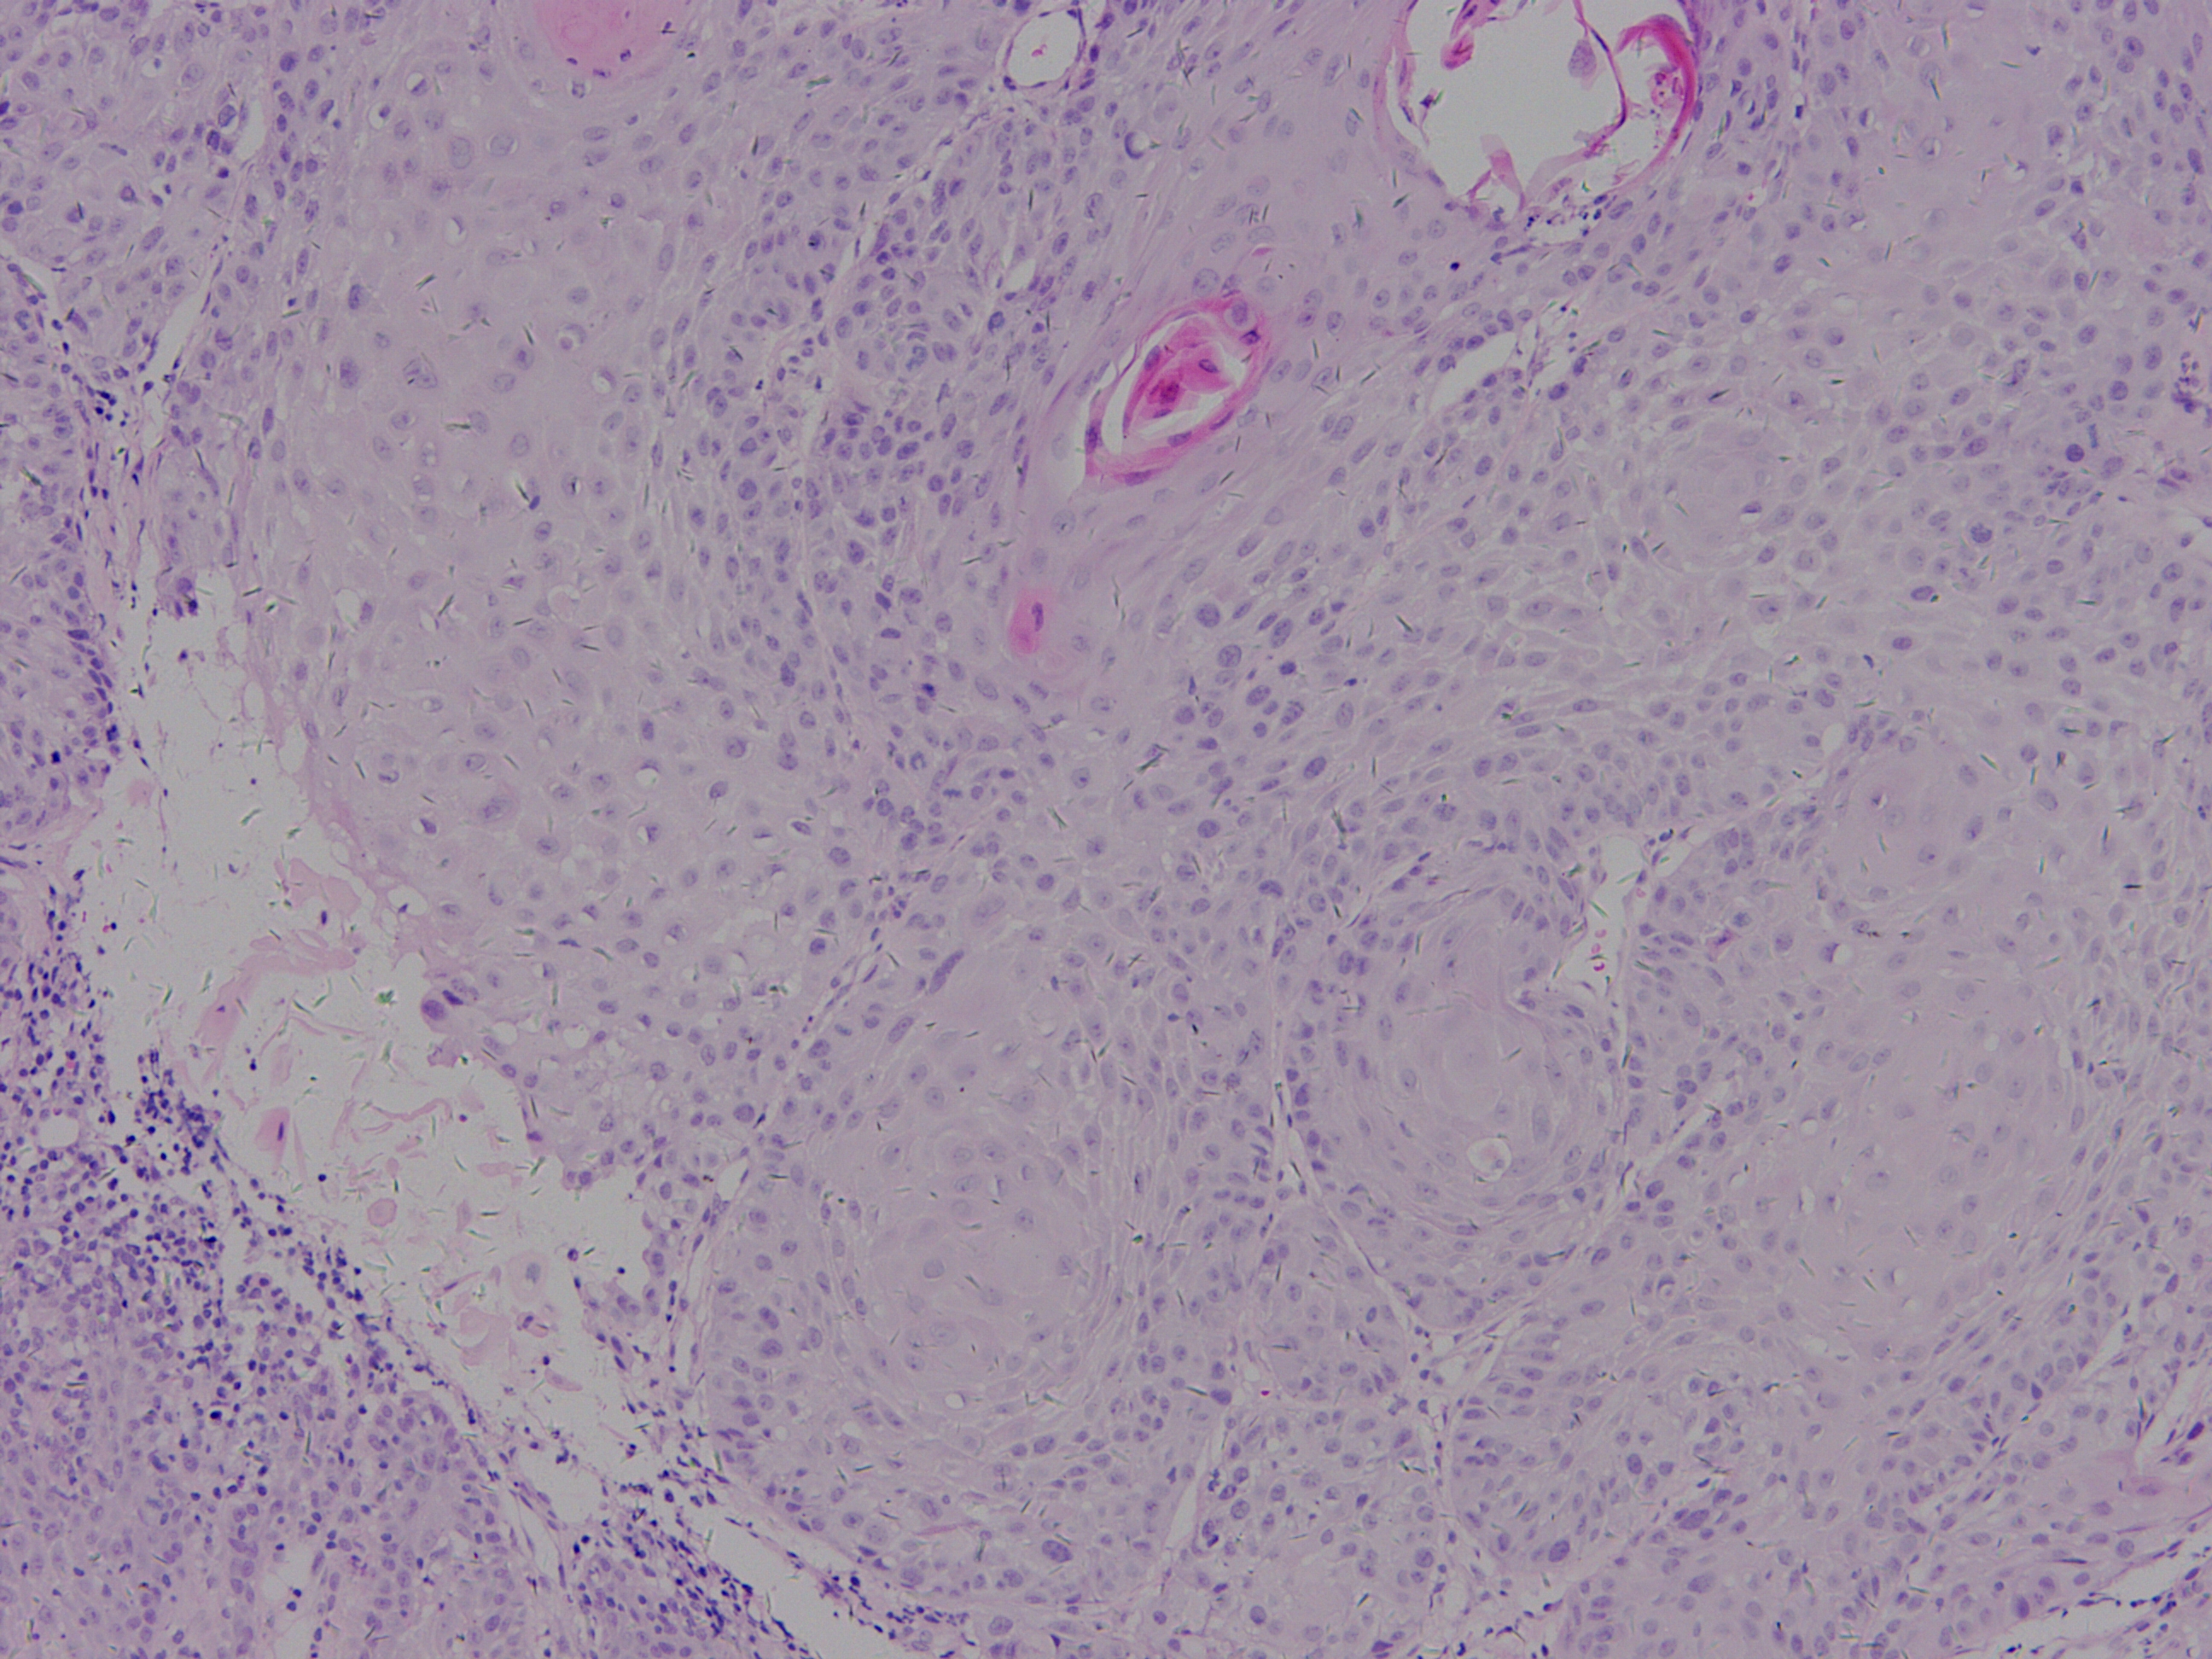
Above: ×100.
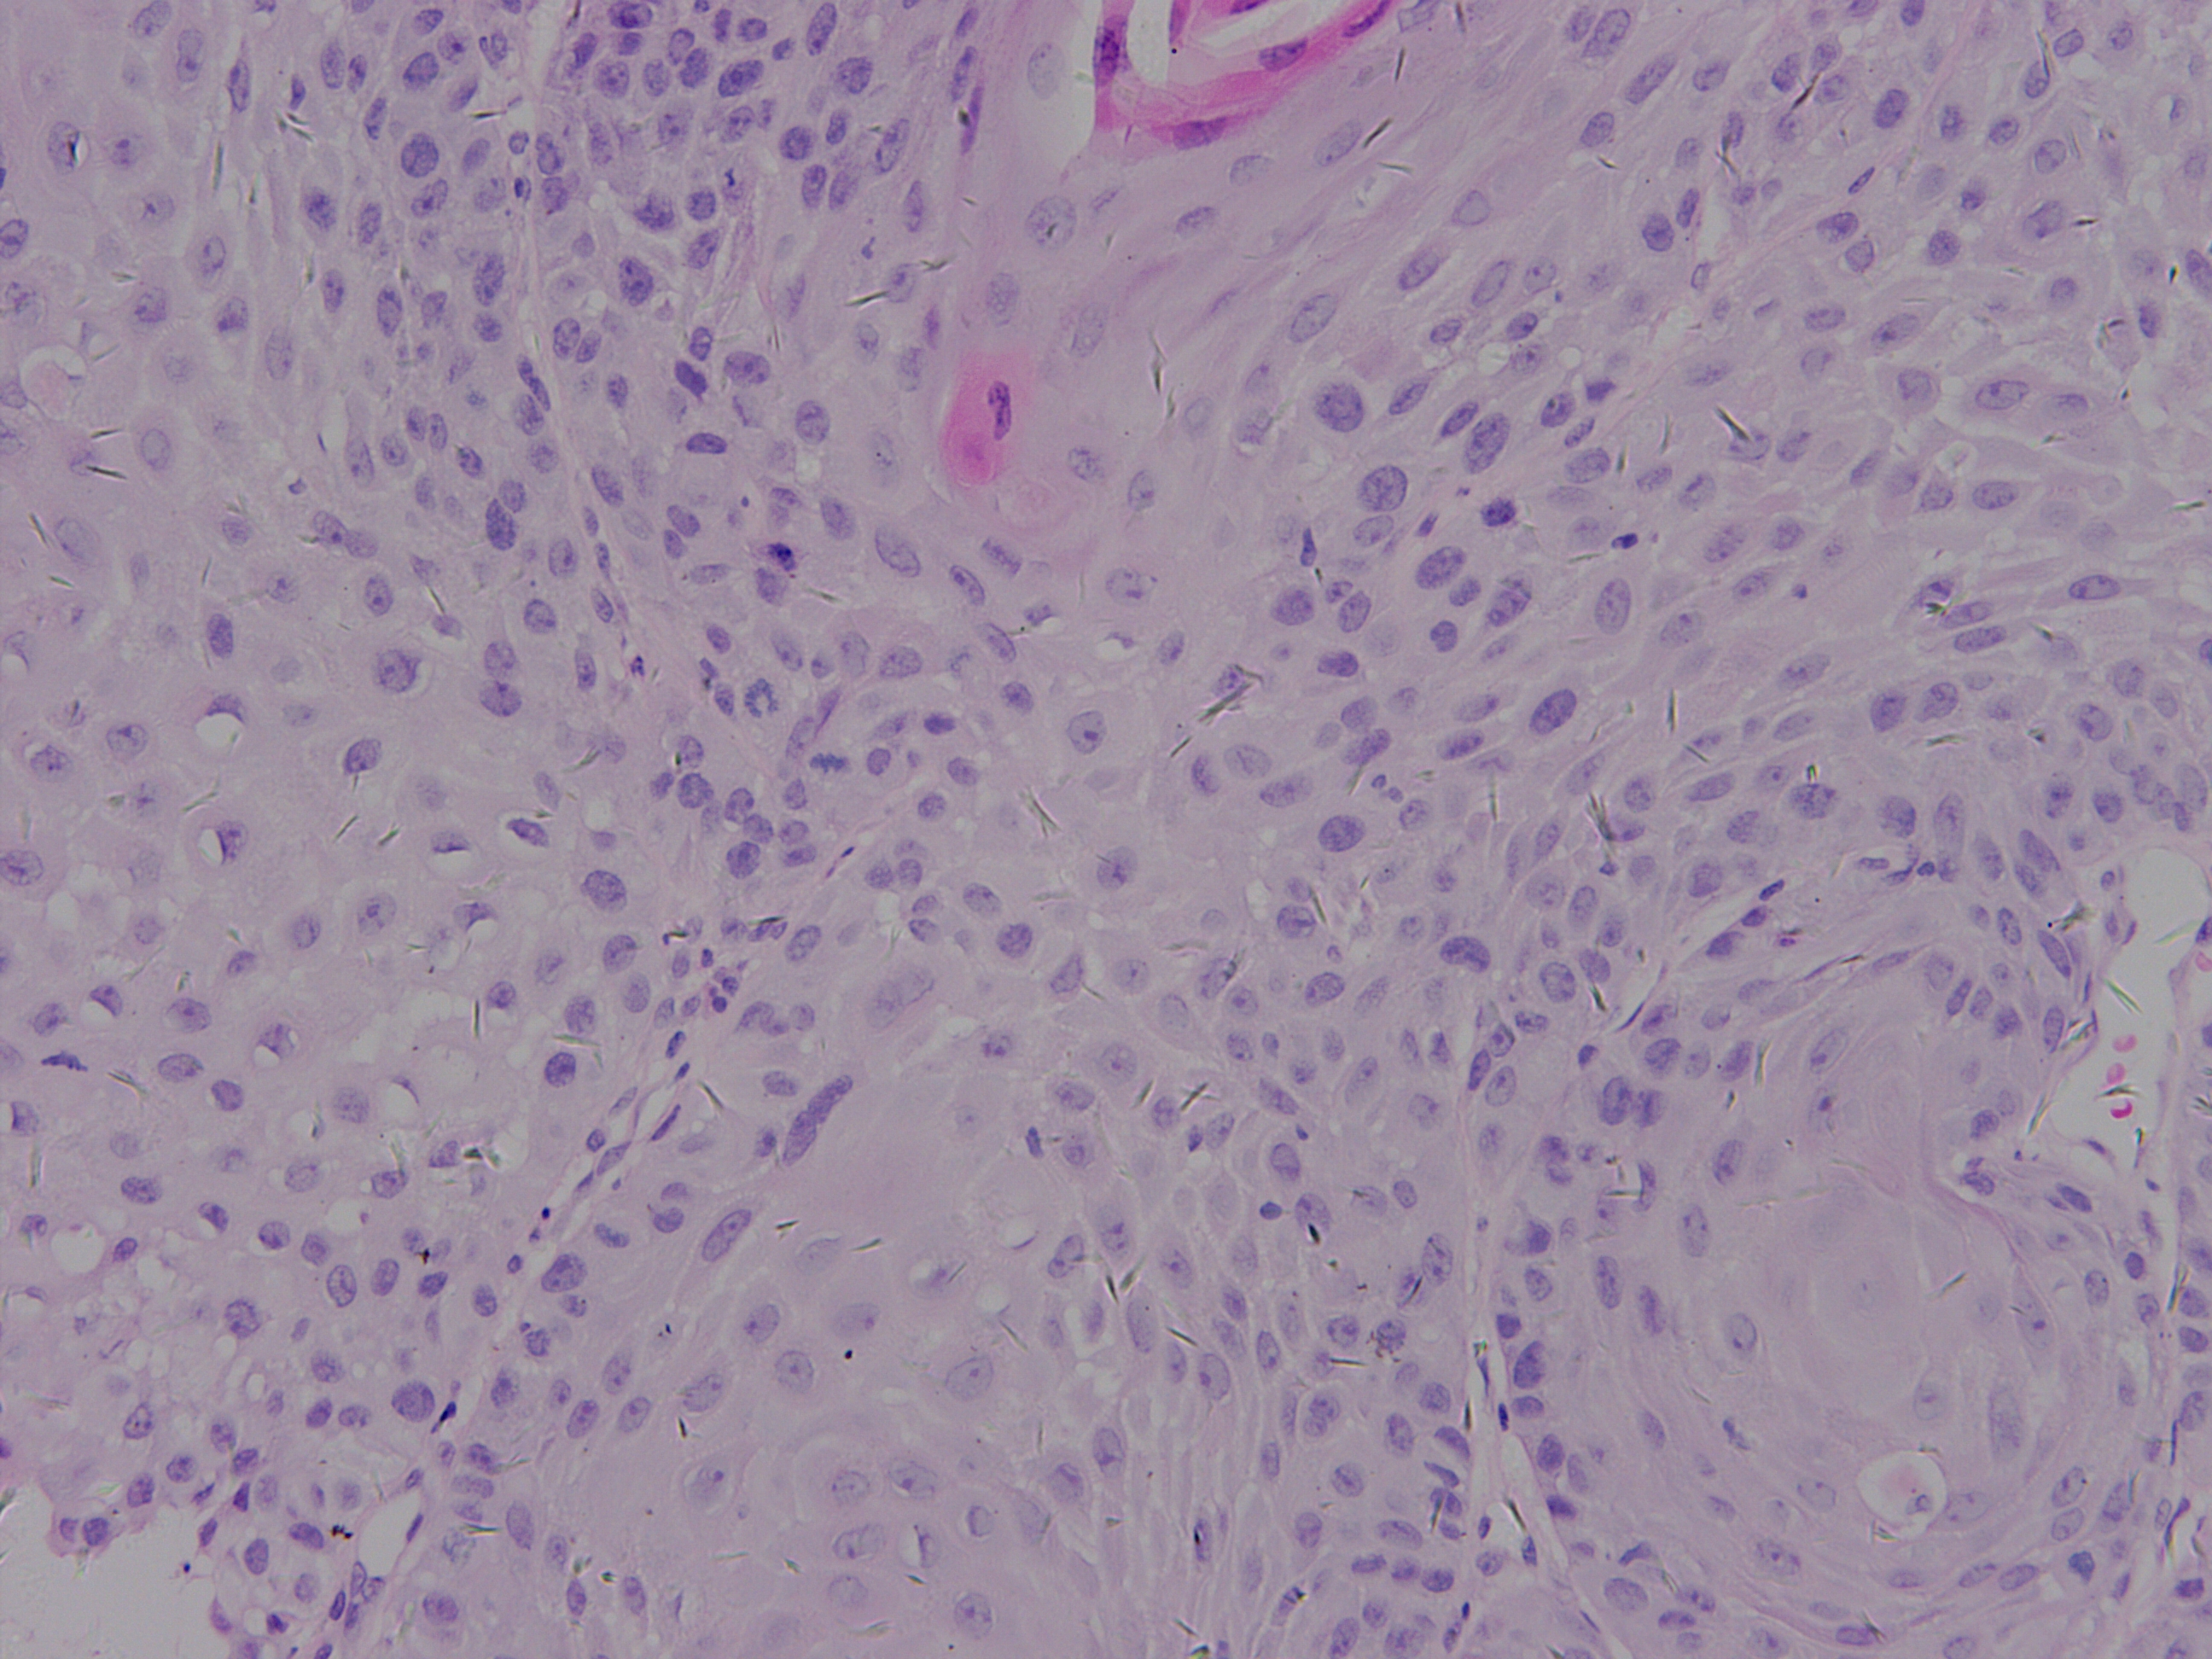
Above: ×200.
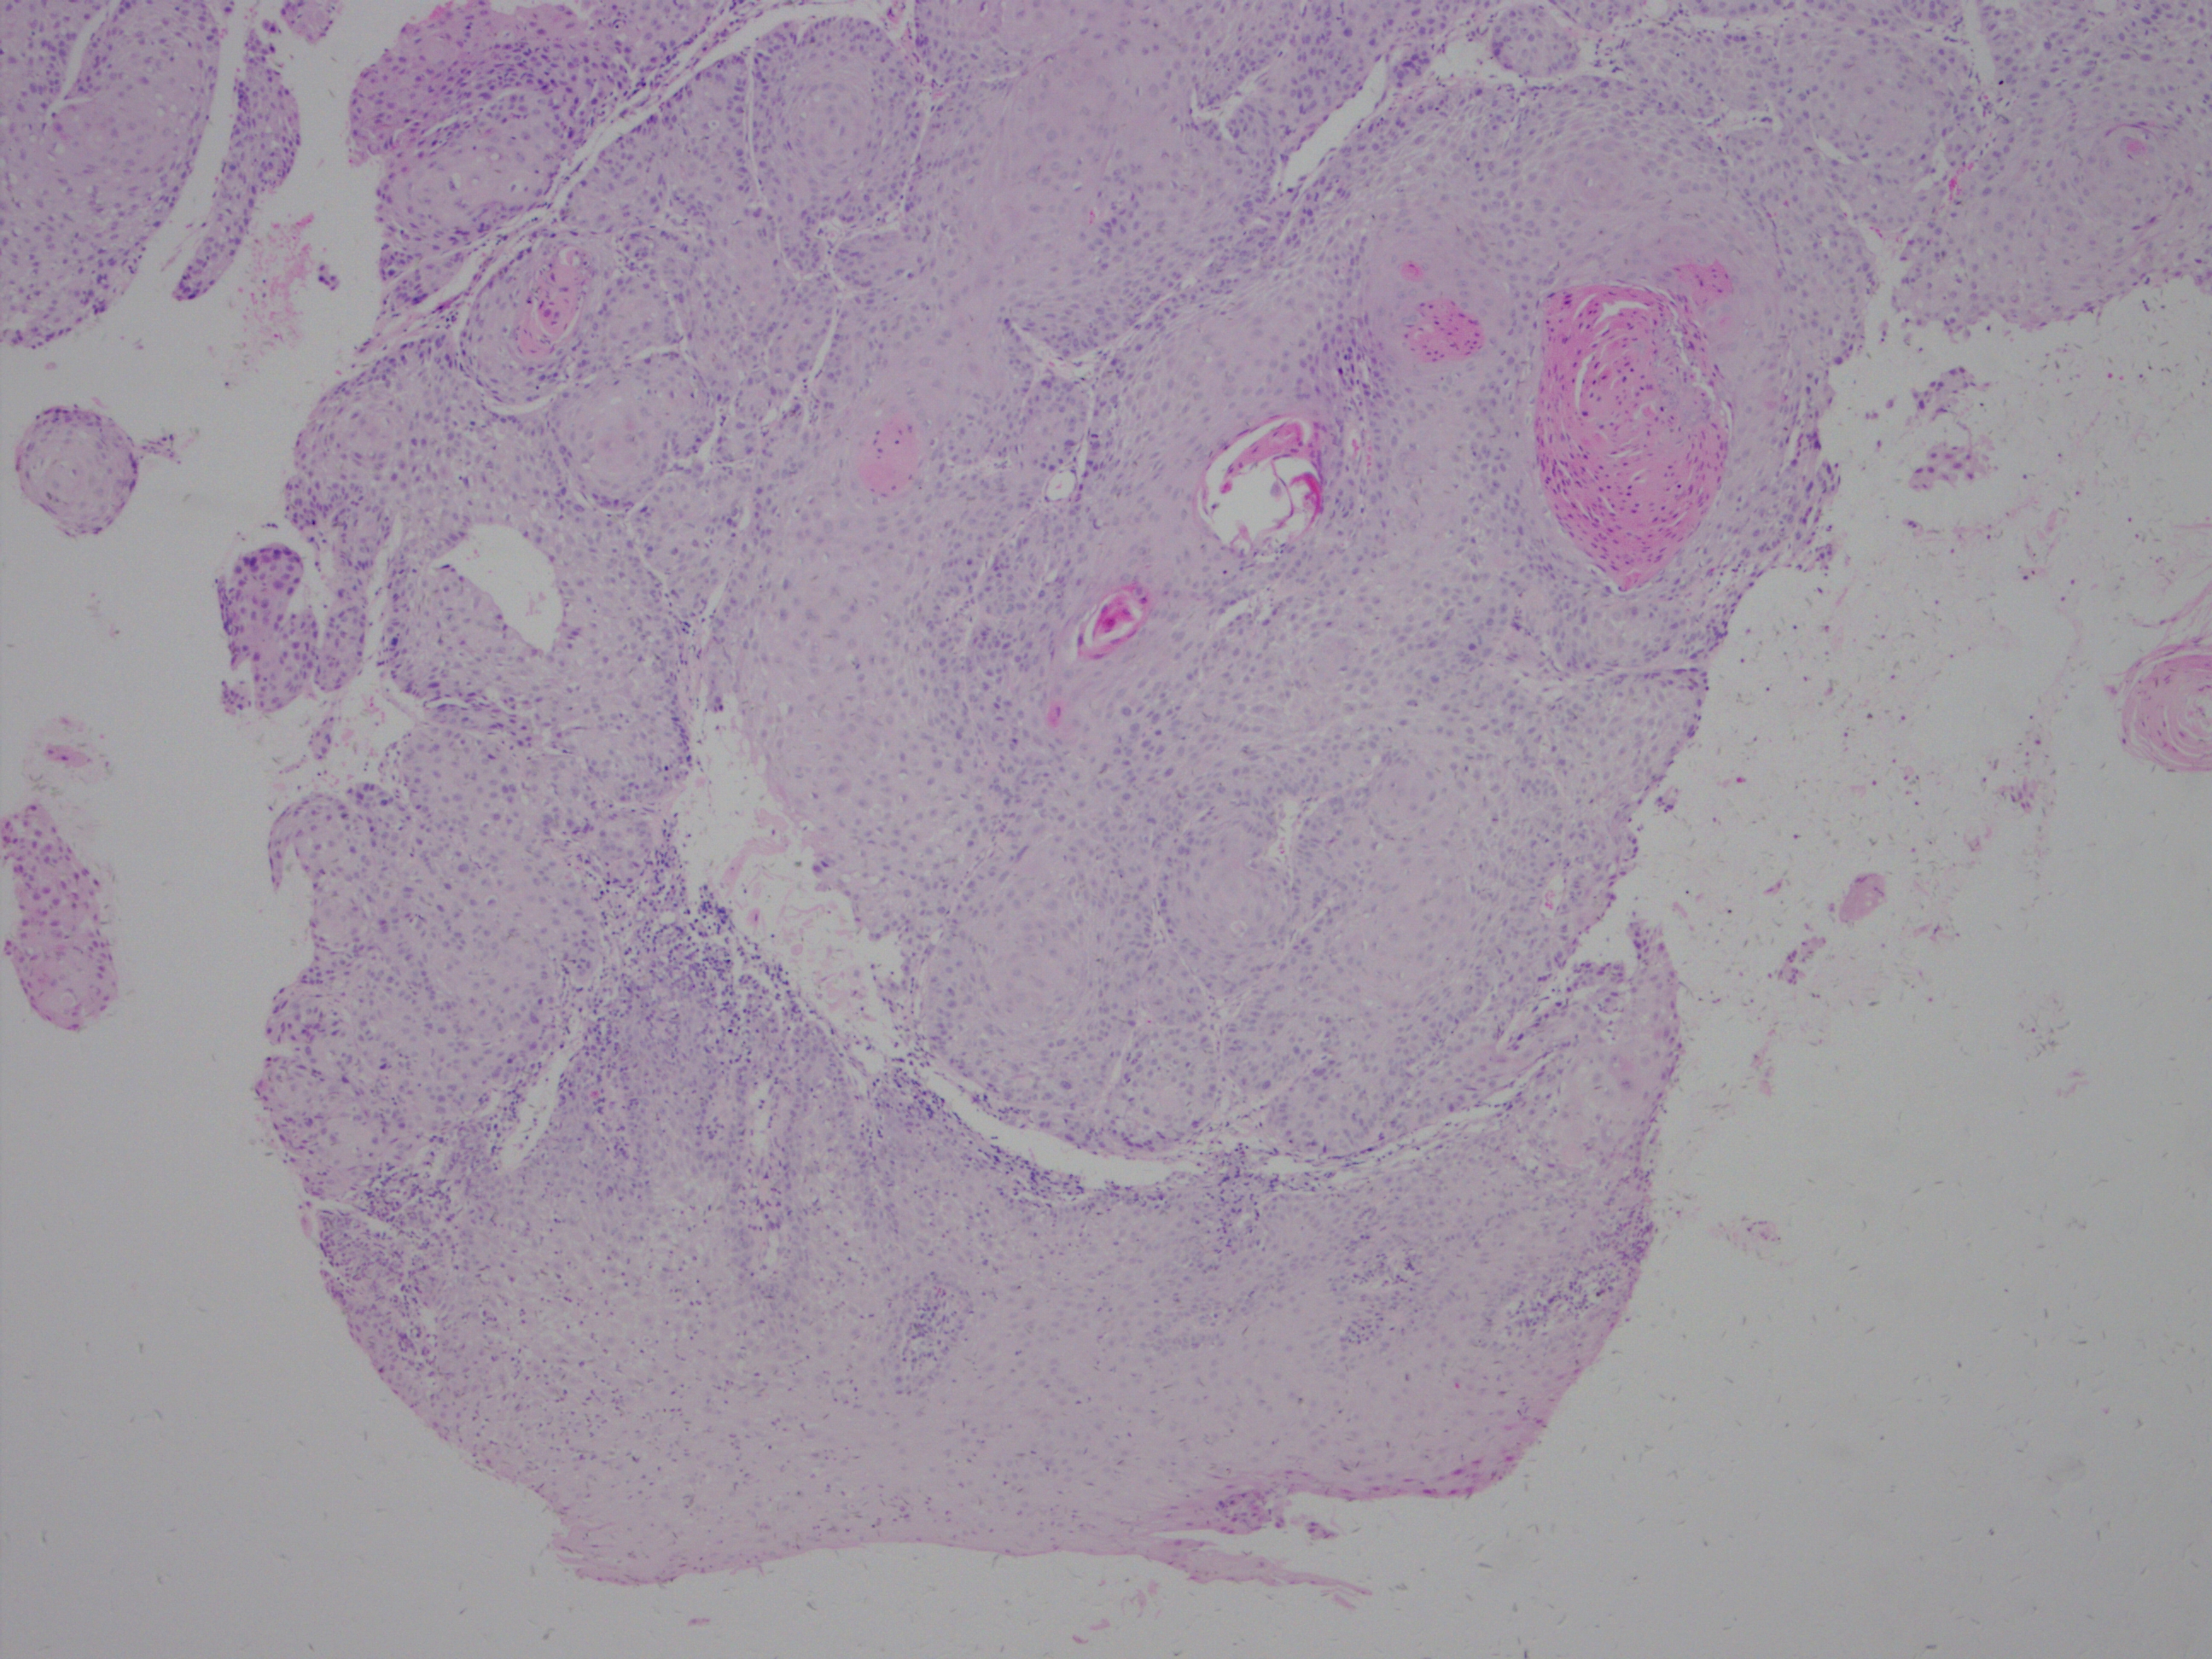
Above: ×40.
Hematoxylin and eosin section from the gingiva or jaw, with the tumor photographed through the microscope.
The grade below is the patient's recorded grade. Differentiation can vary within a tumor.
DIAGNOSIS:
Well differentiated oral squamous cell carcinoma.